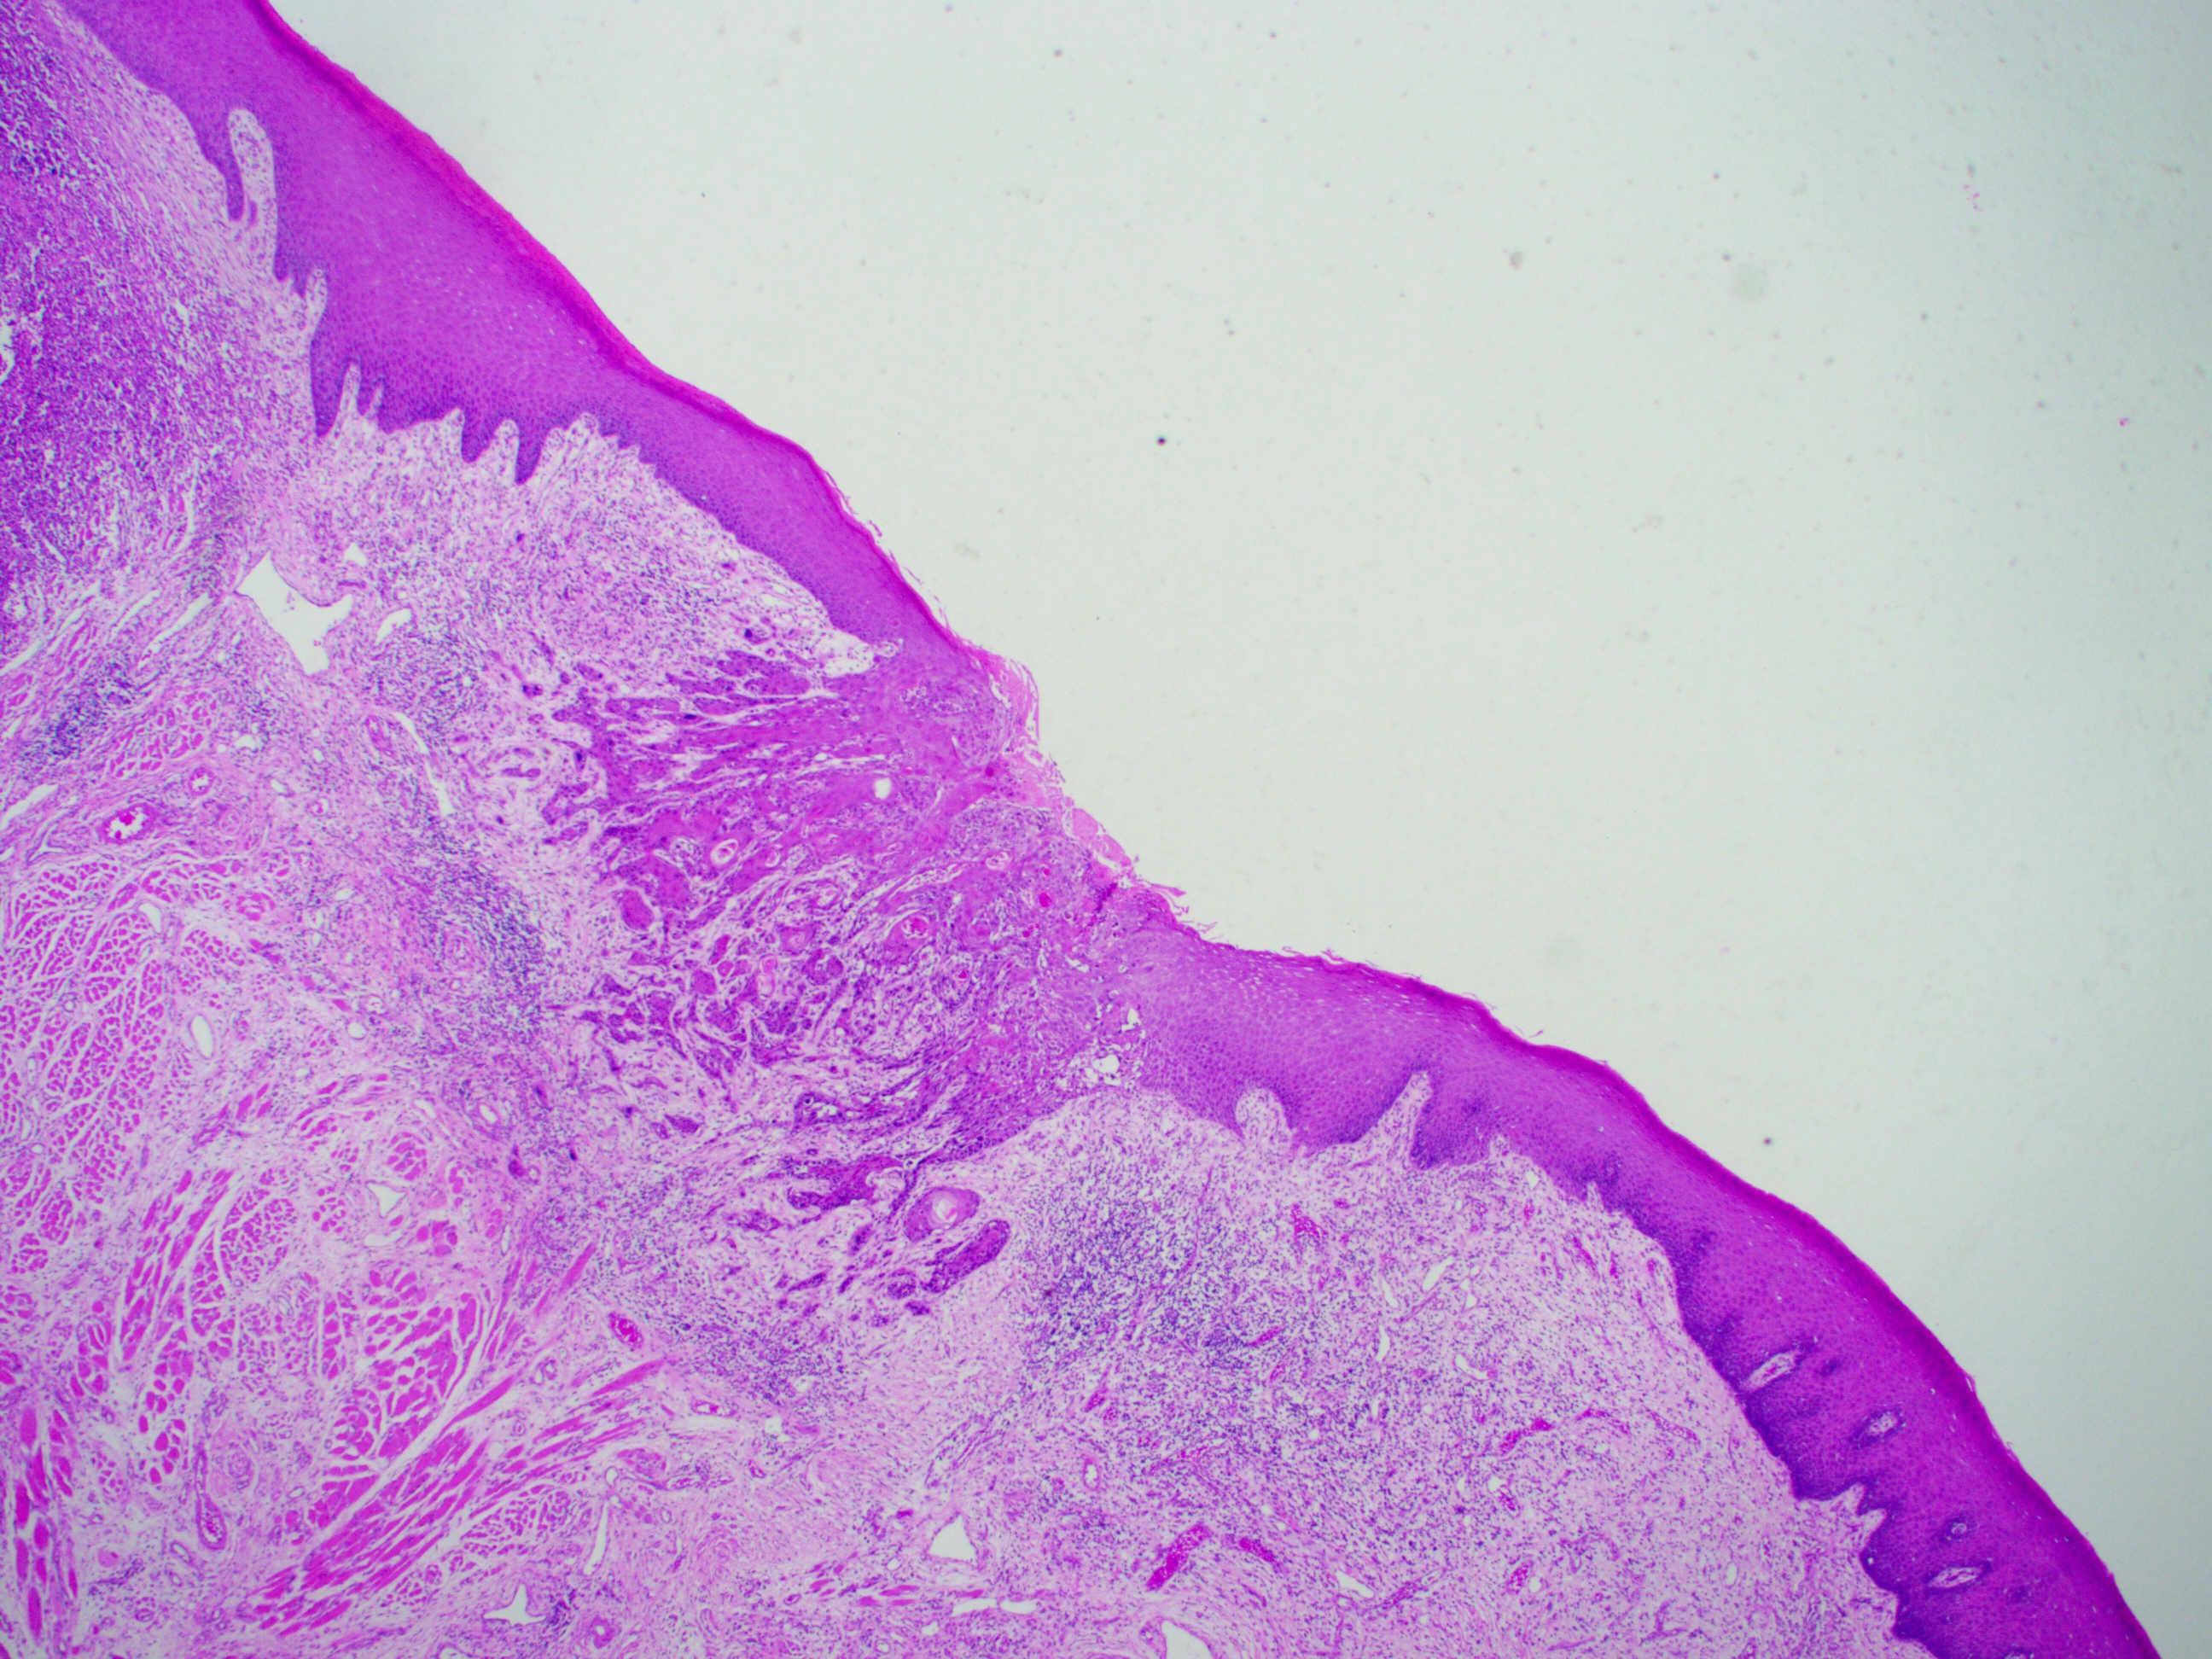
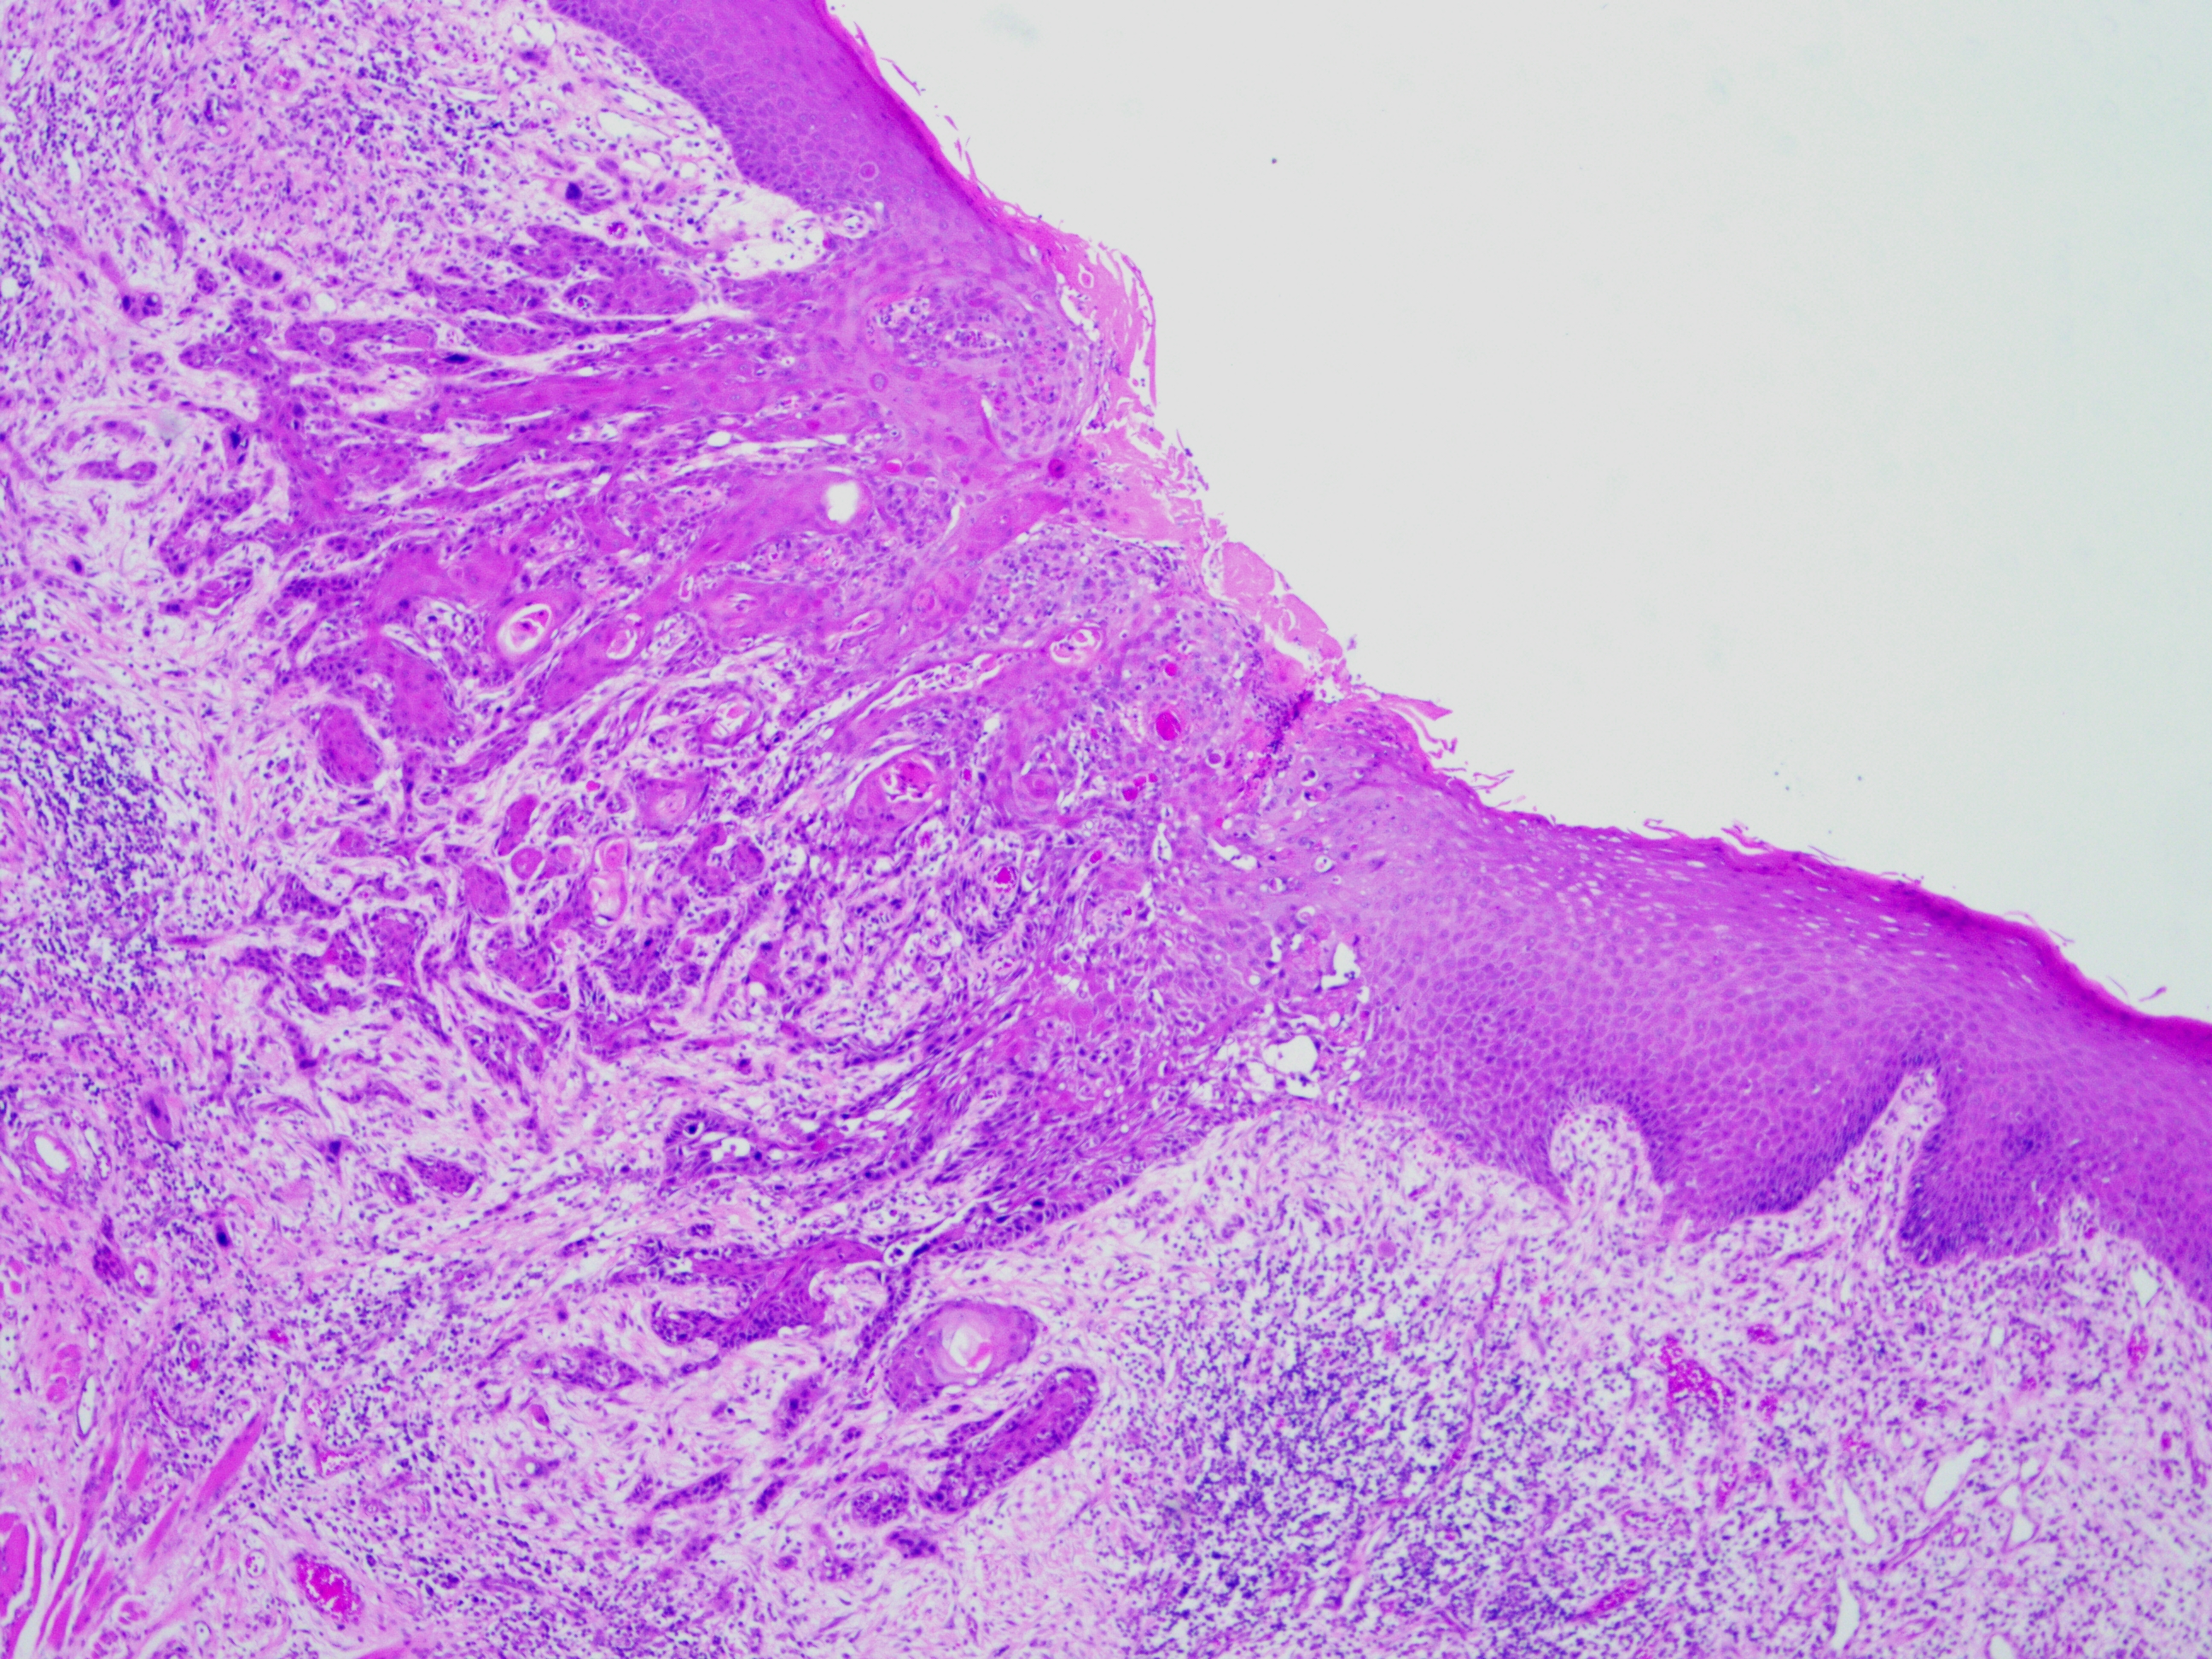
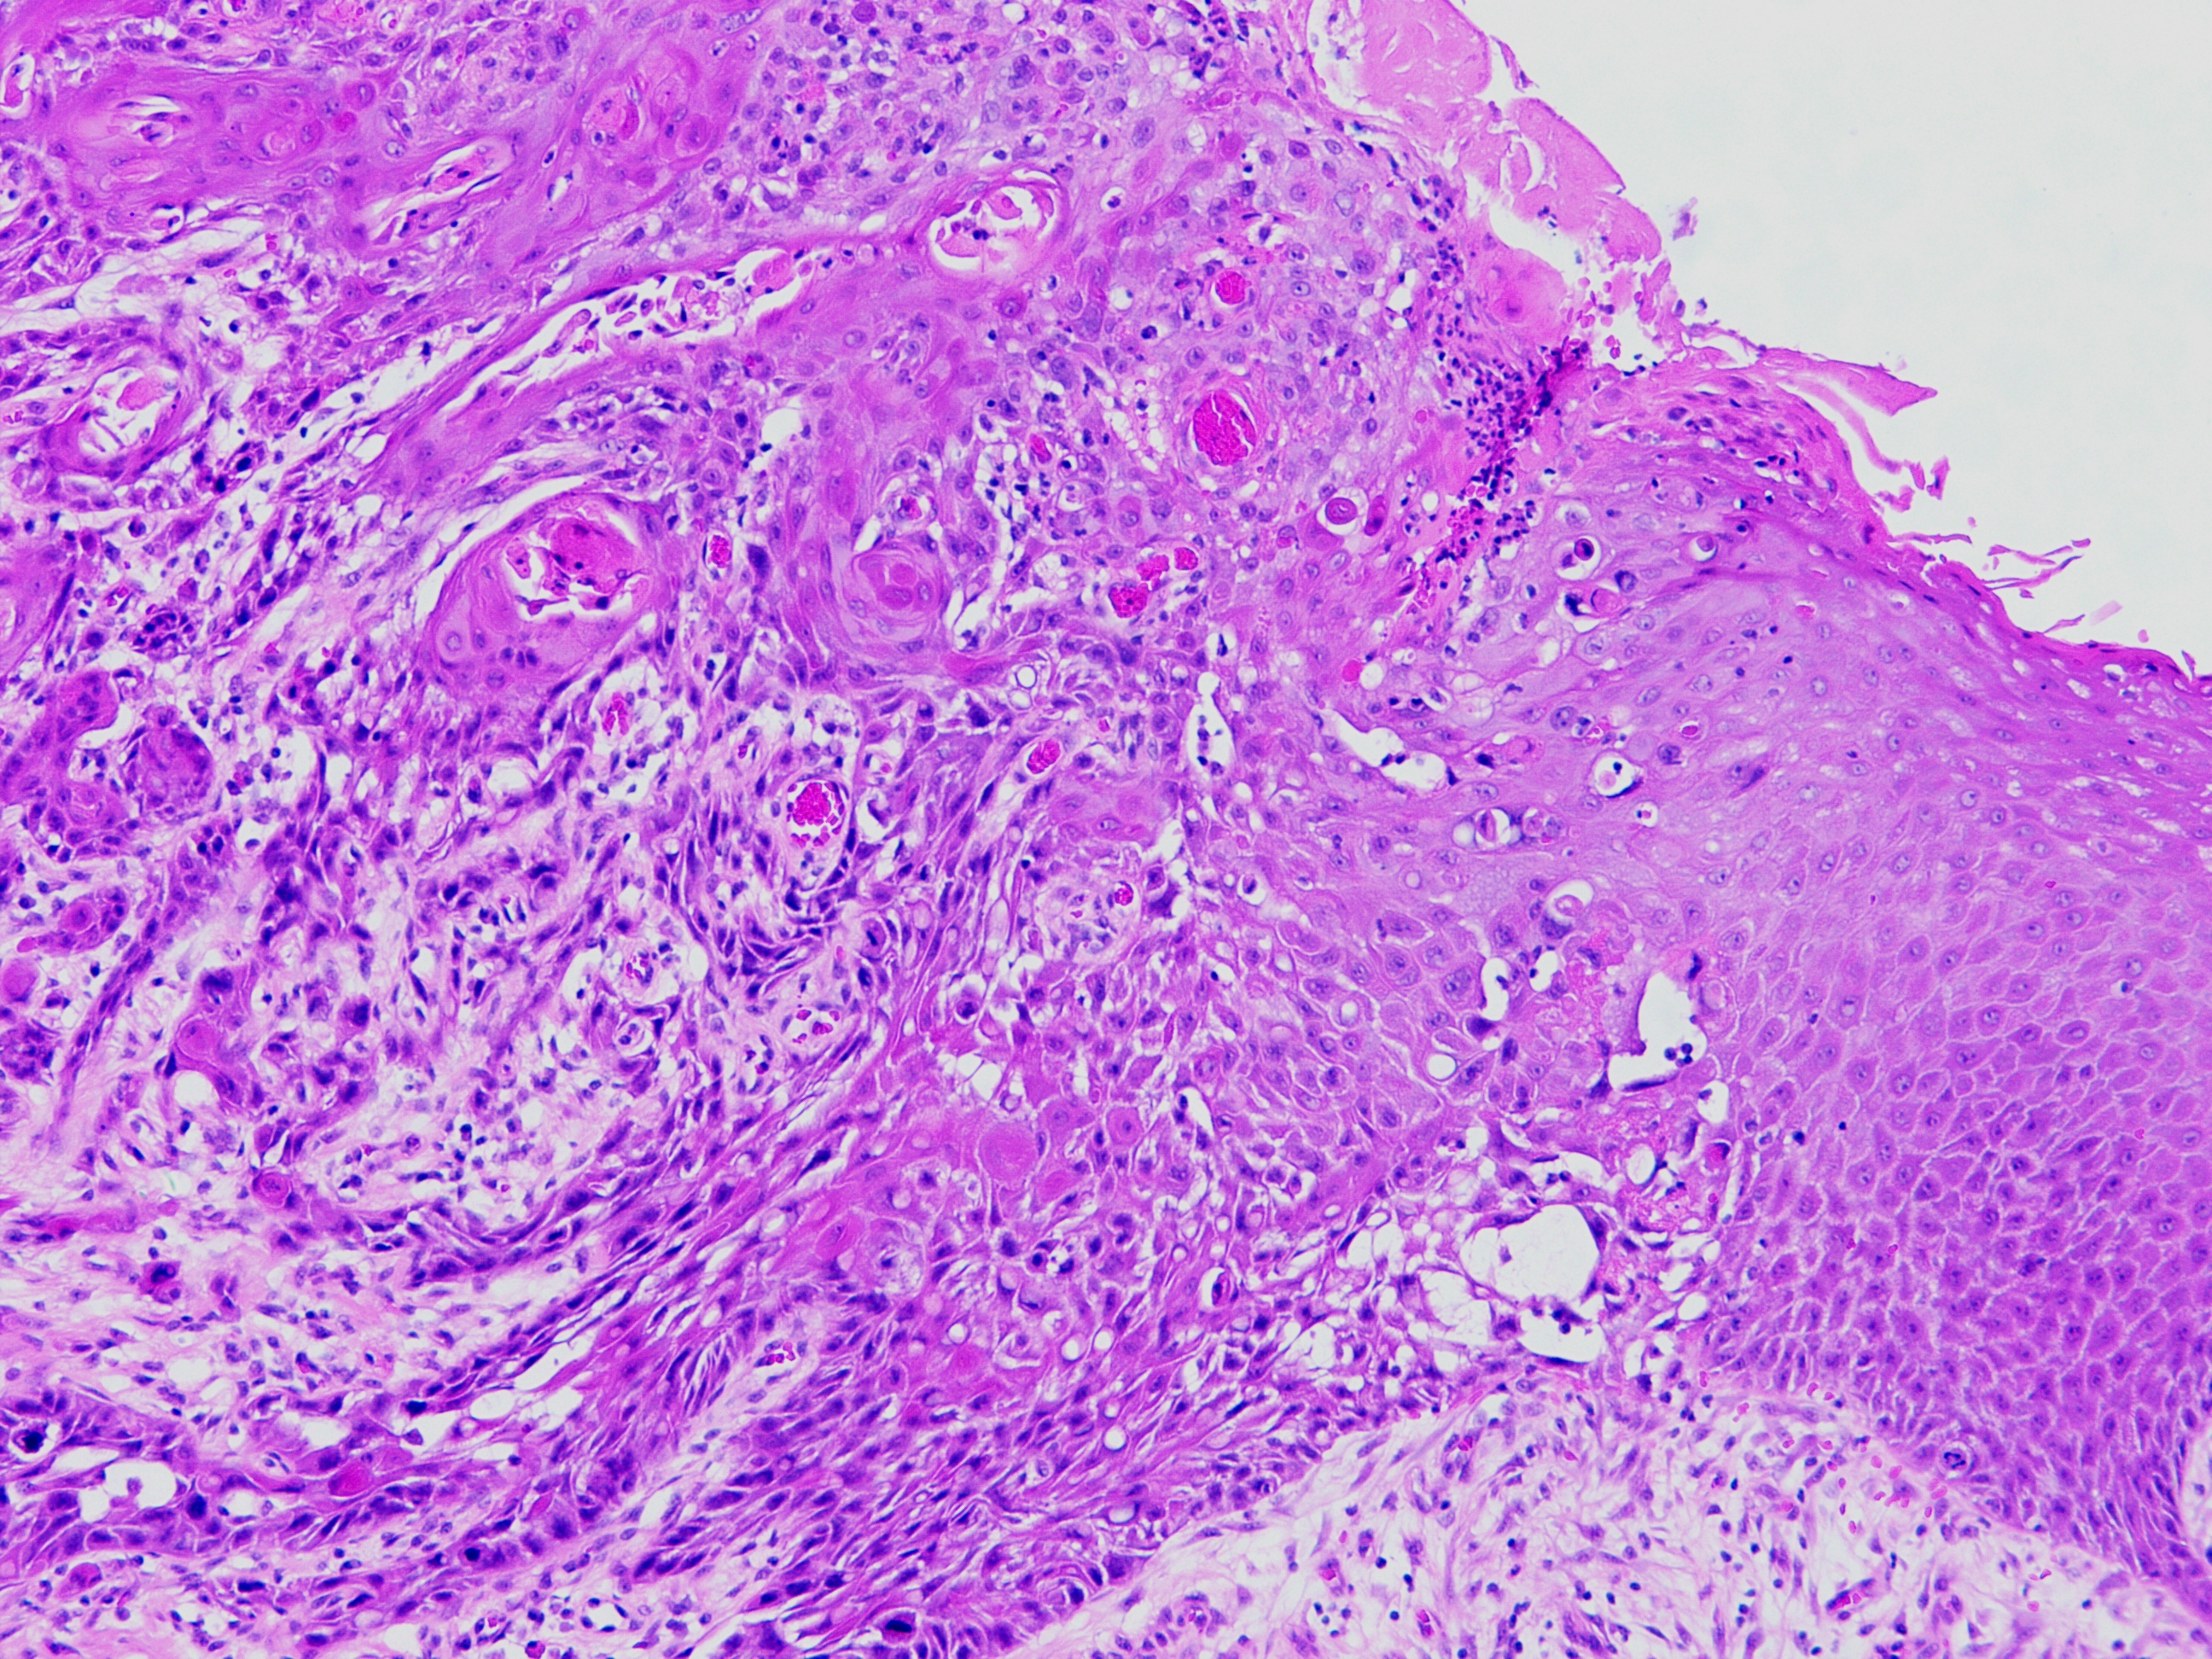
Paraffin section from the tongue, H&E: three views of one area from the lesion at ×20, ×40 and ×100, in that order.
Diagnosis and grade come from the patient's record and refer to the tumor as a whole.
Diagnosis: squamous cell carcinoma
Differentiation: well differentiated